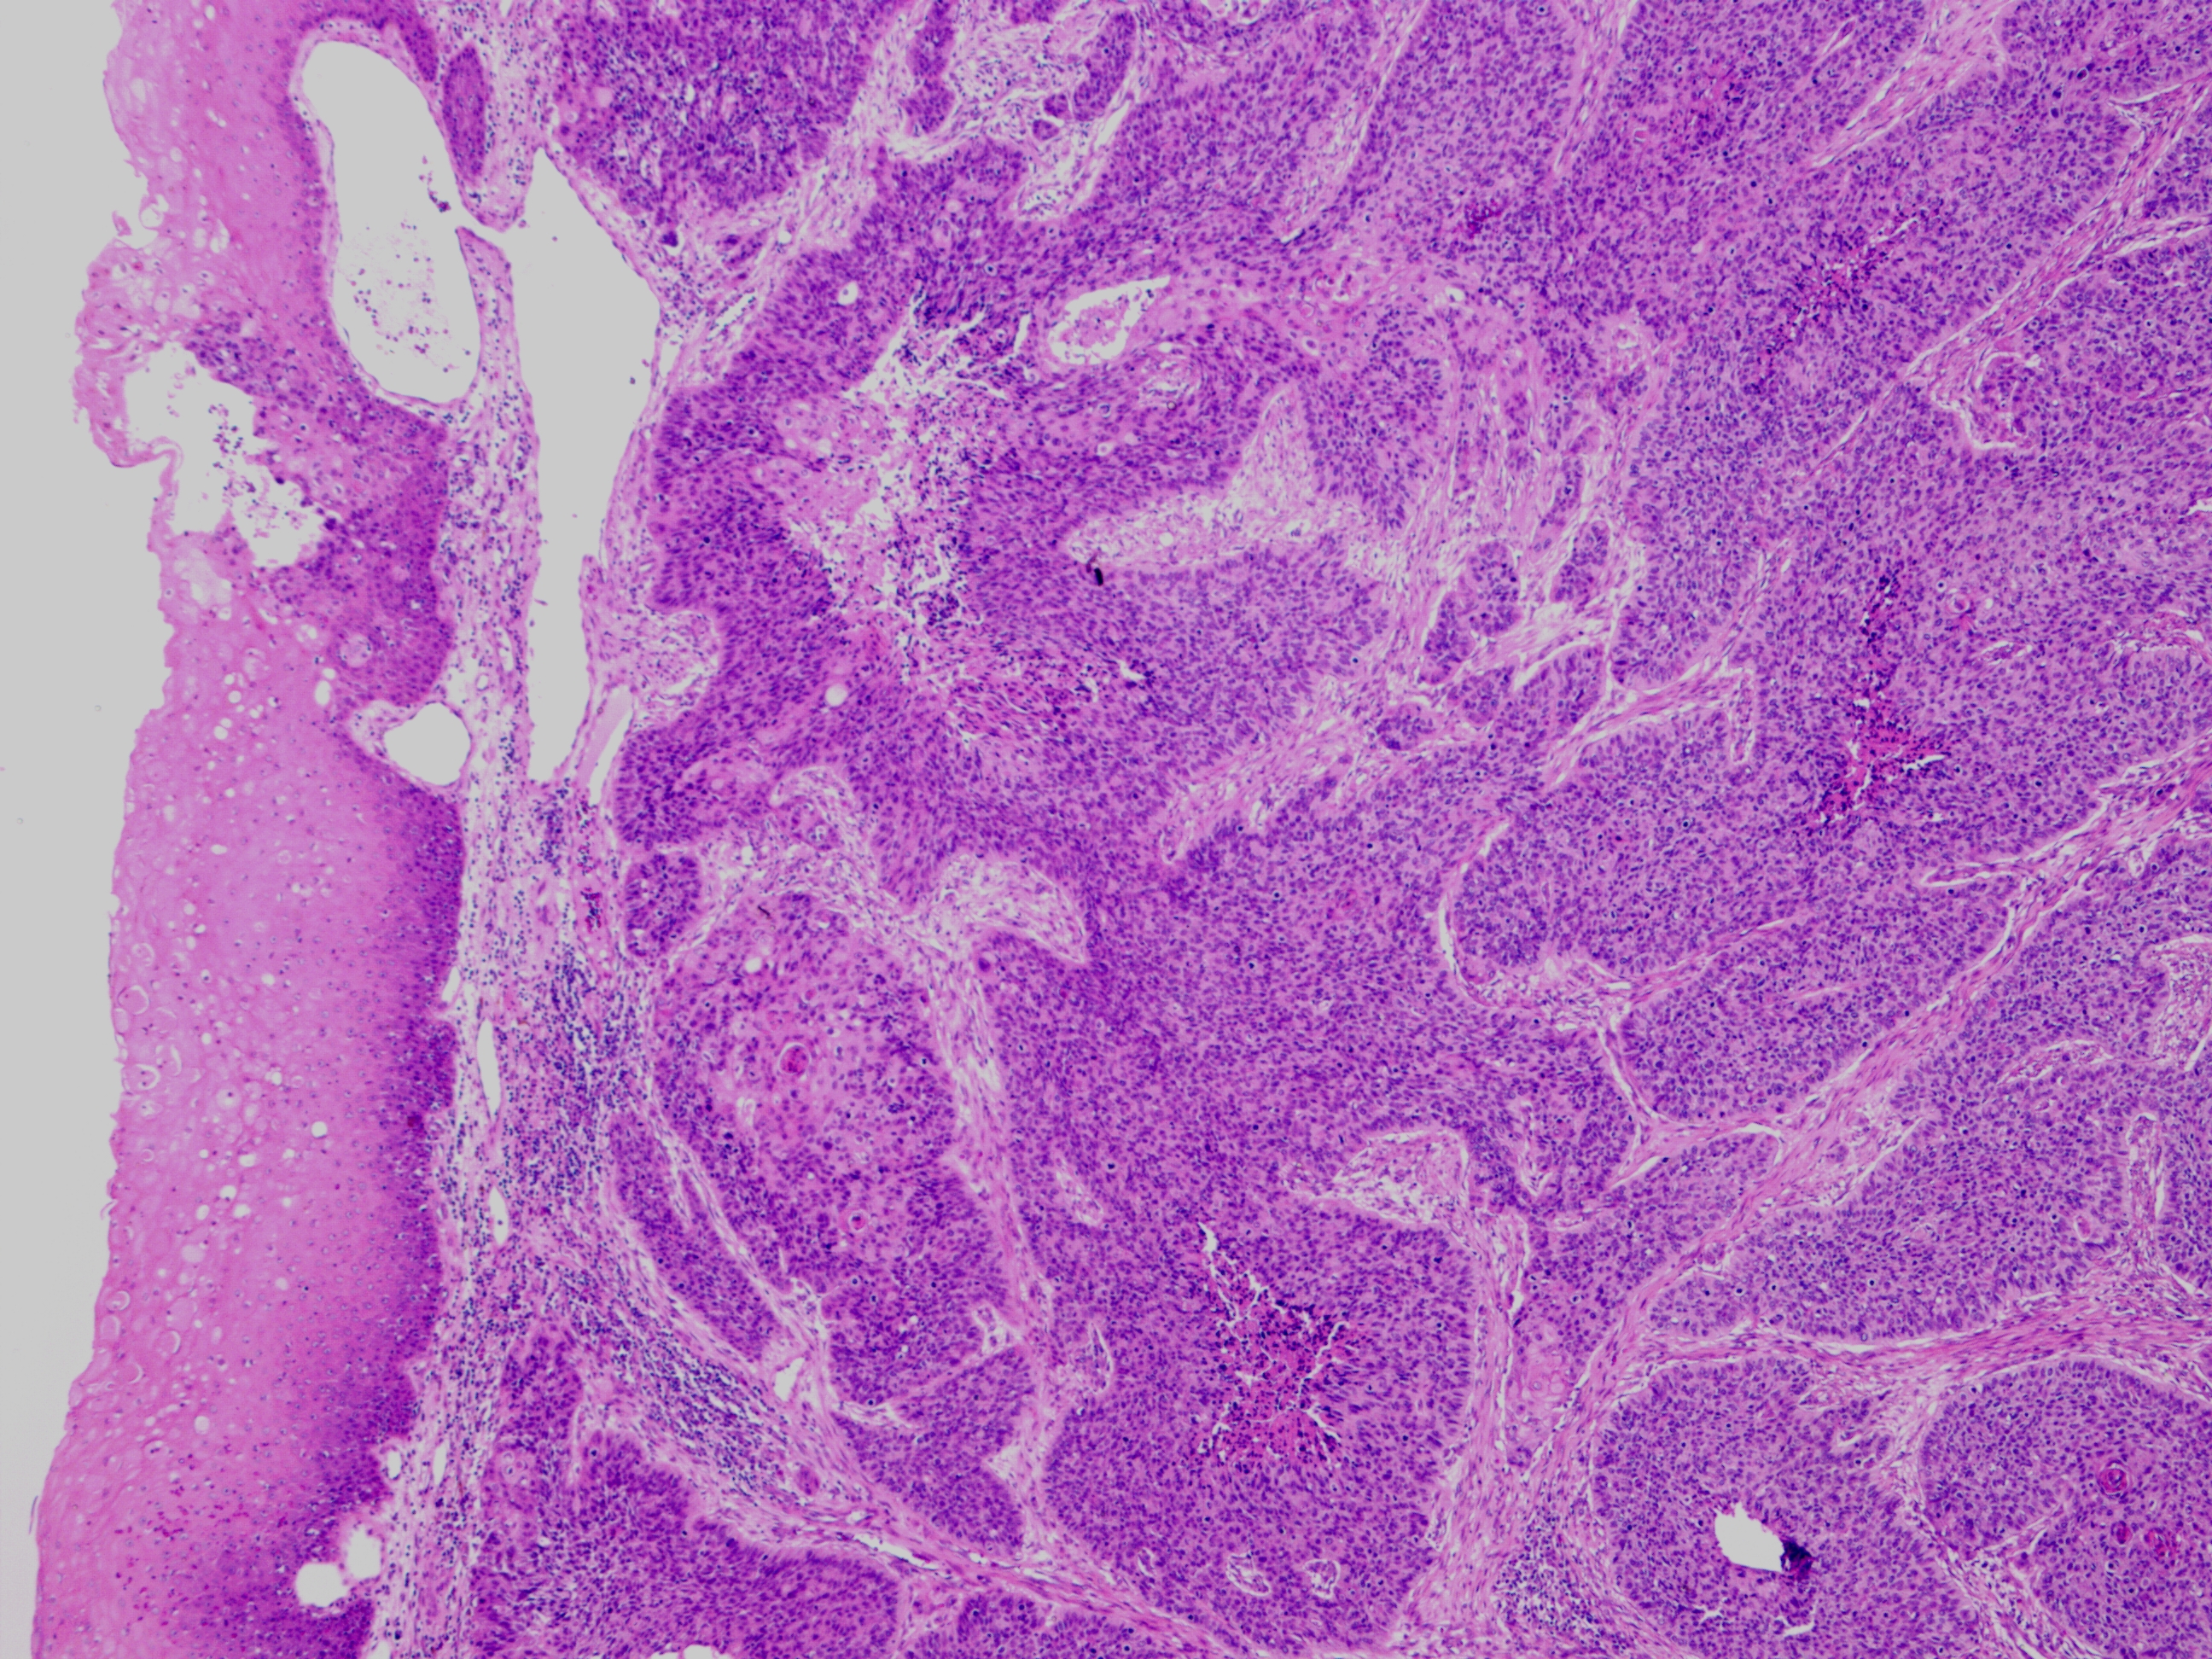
View 1: original magnification ×40.
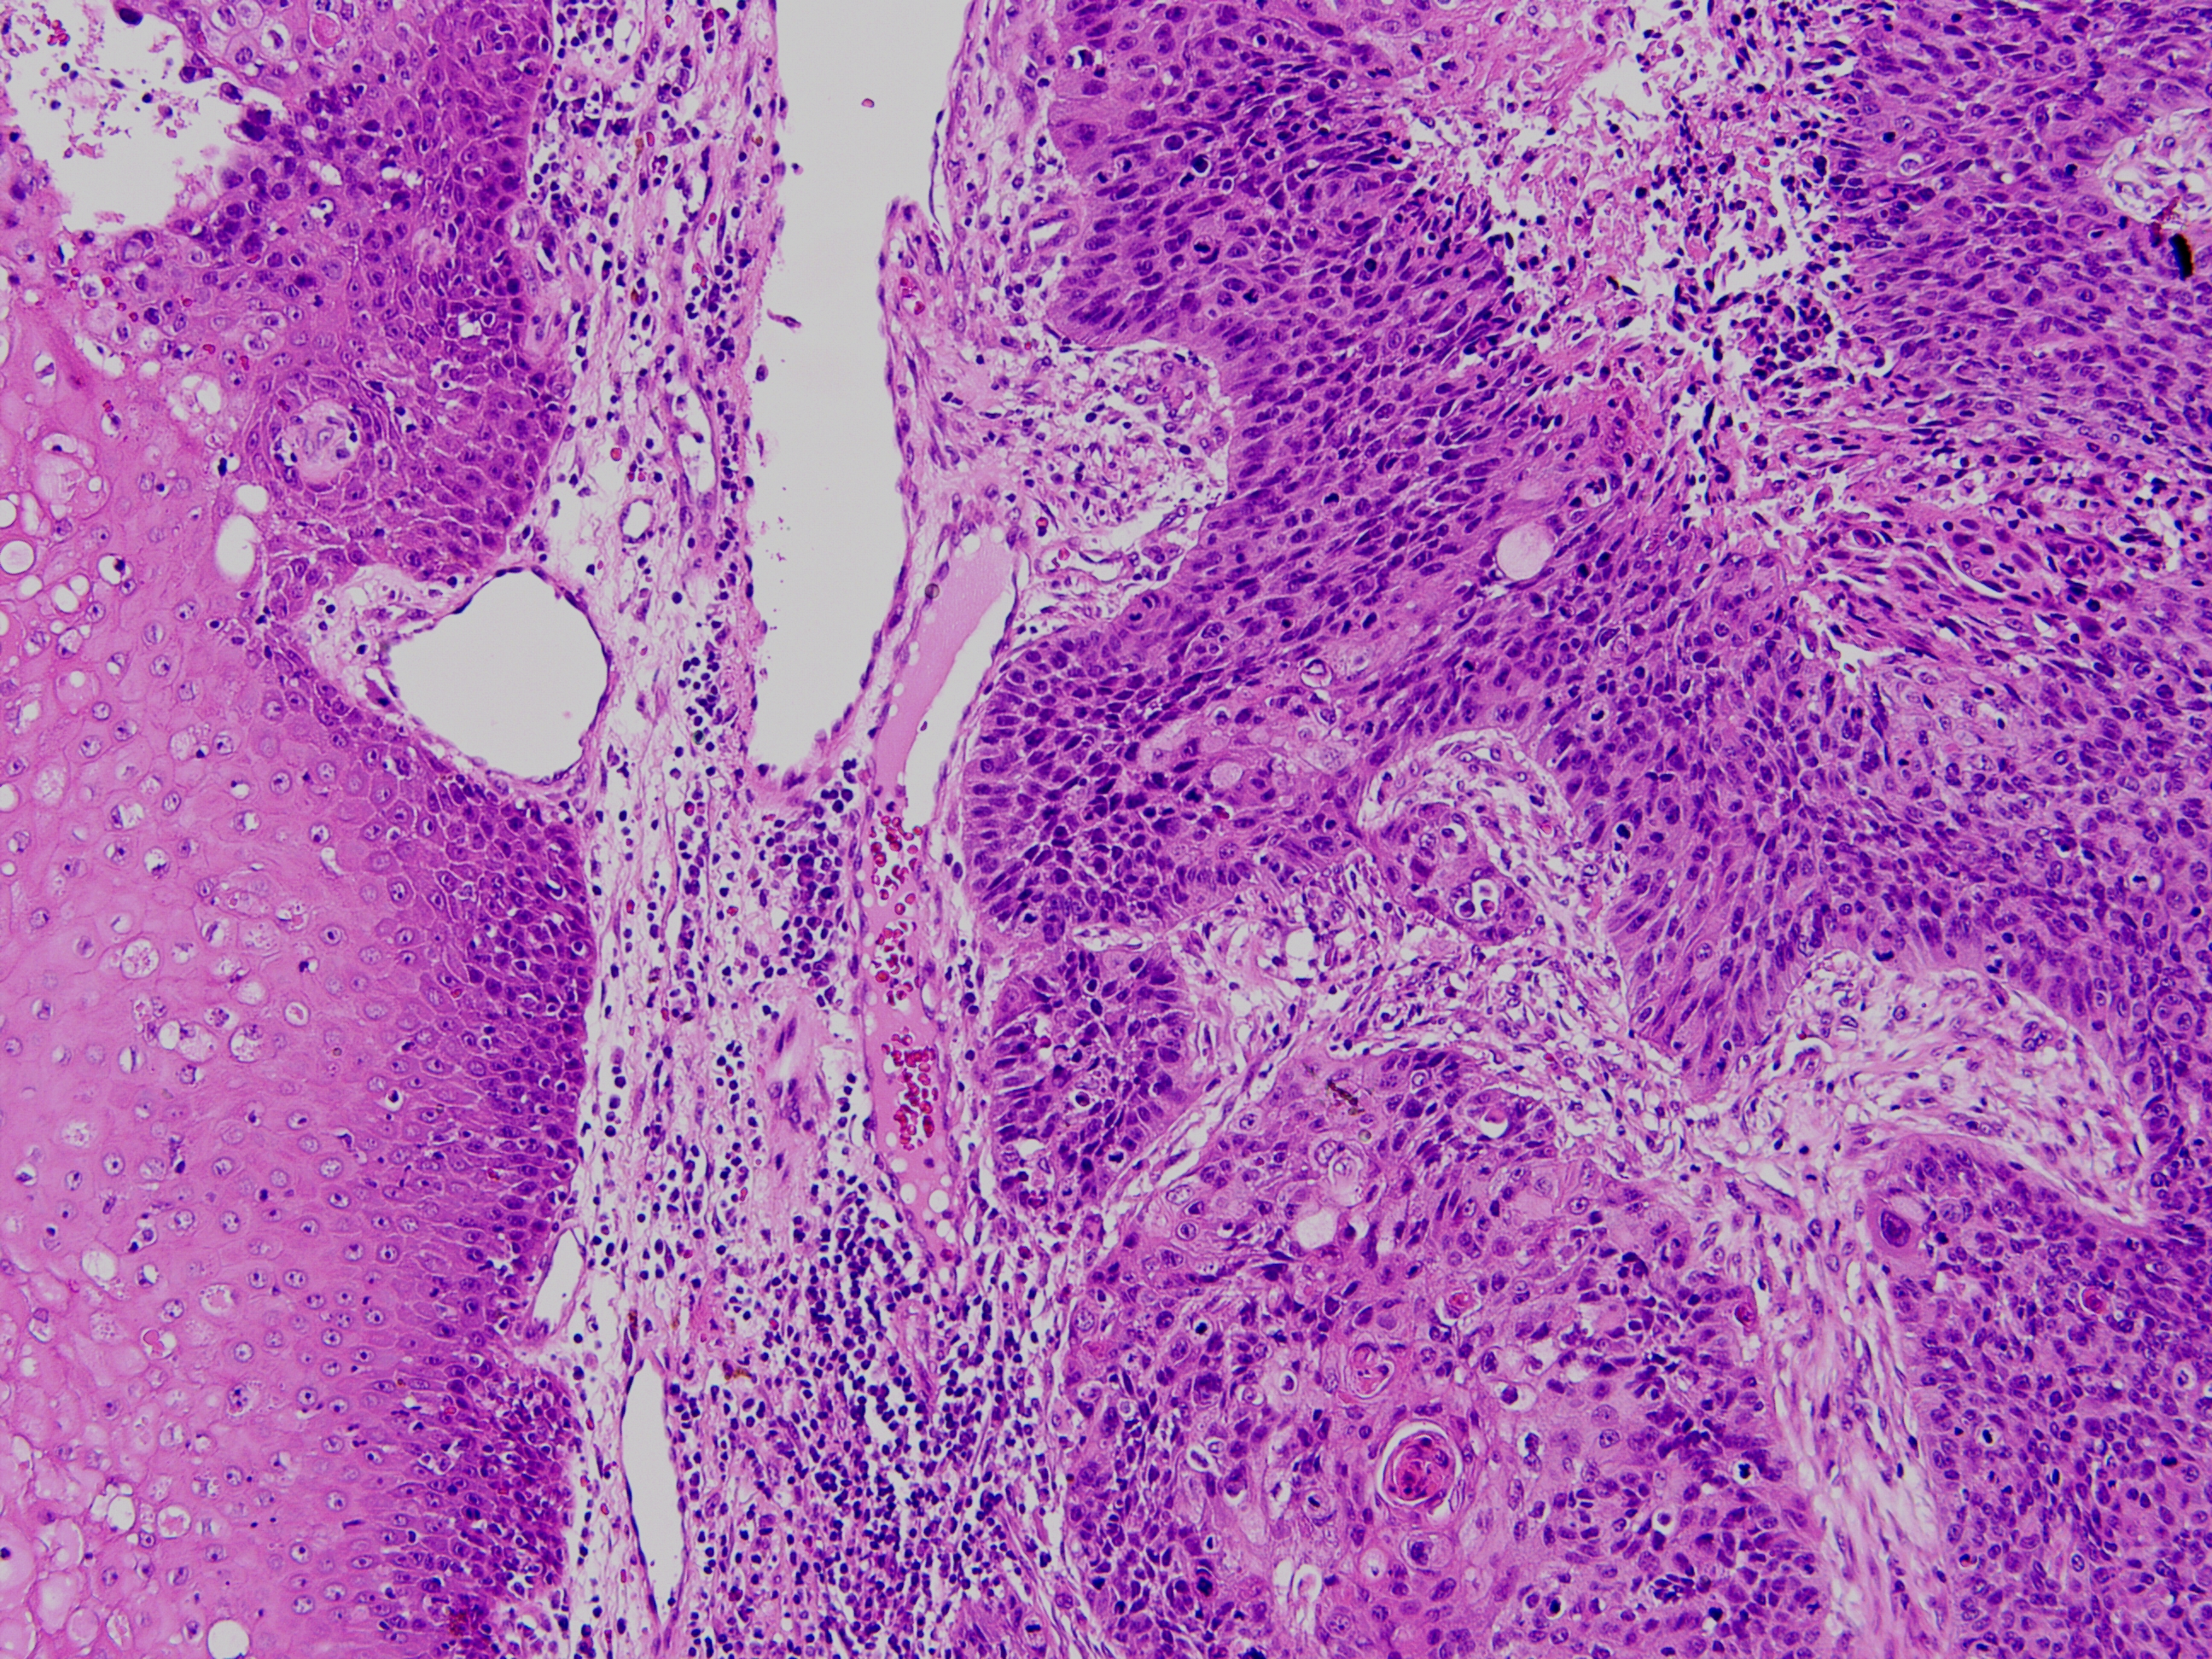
View 2: original magnification ×100.
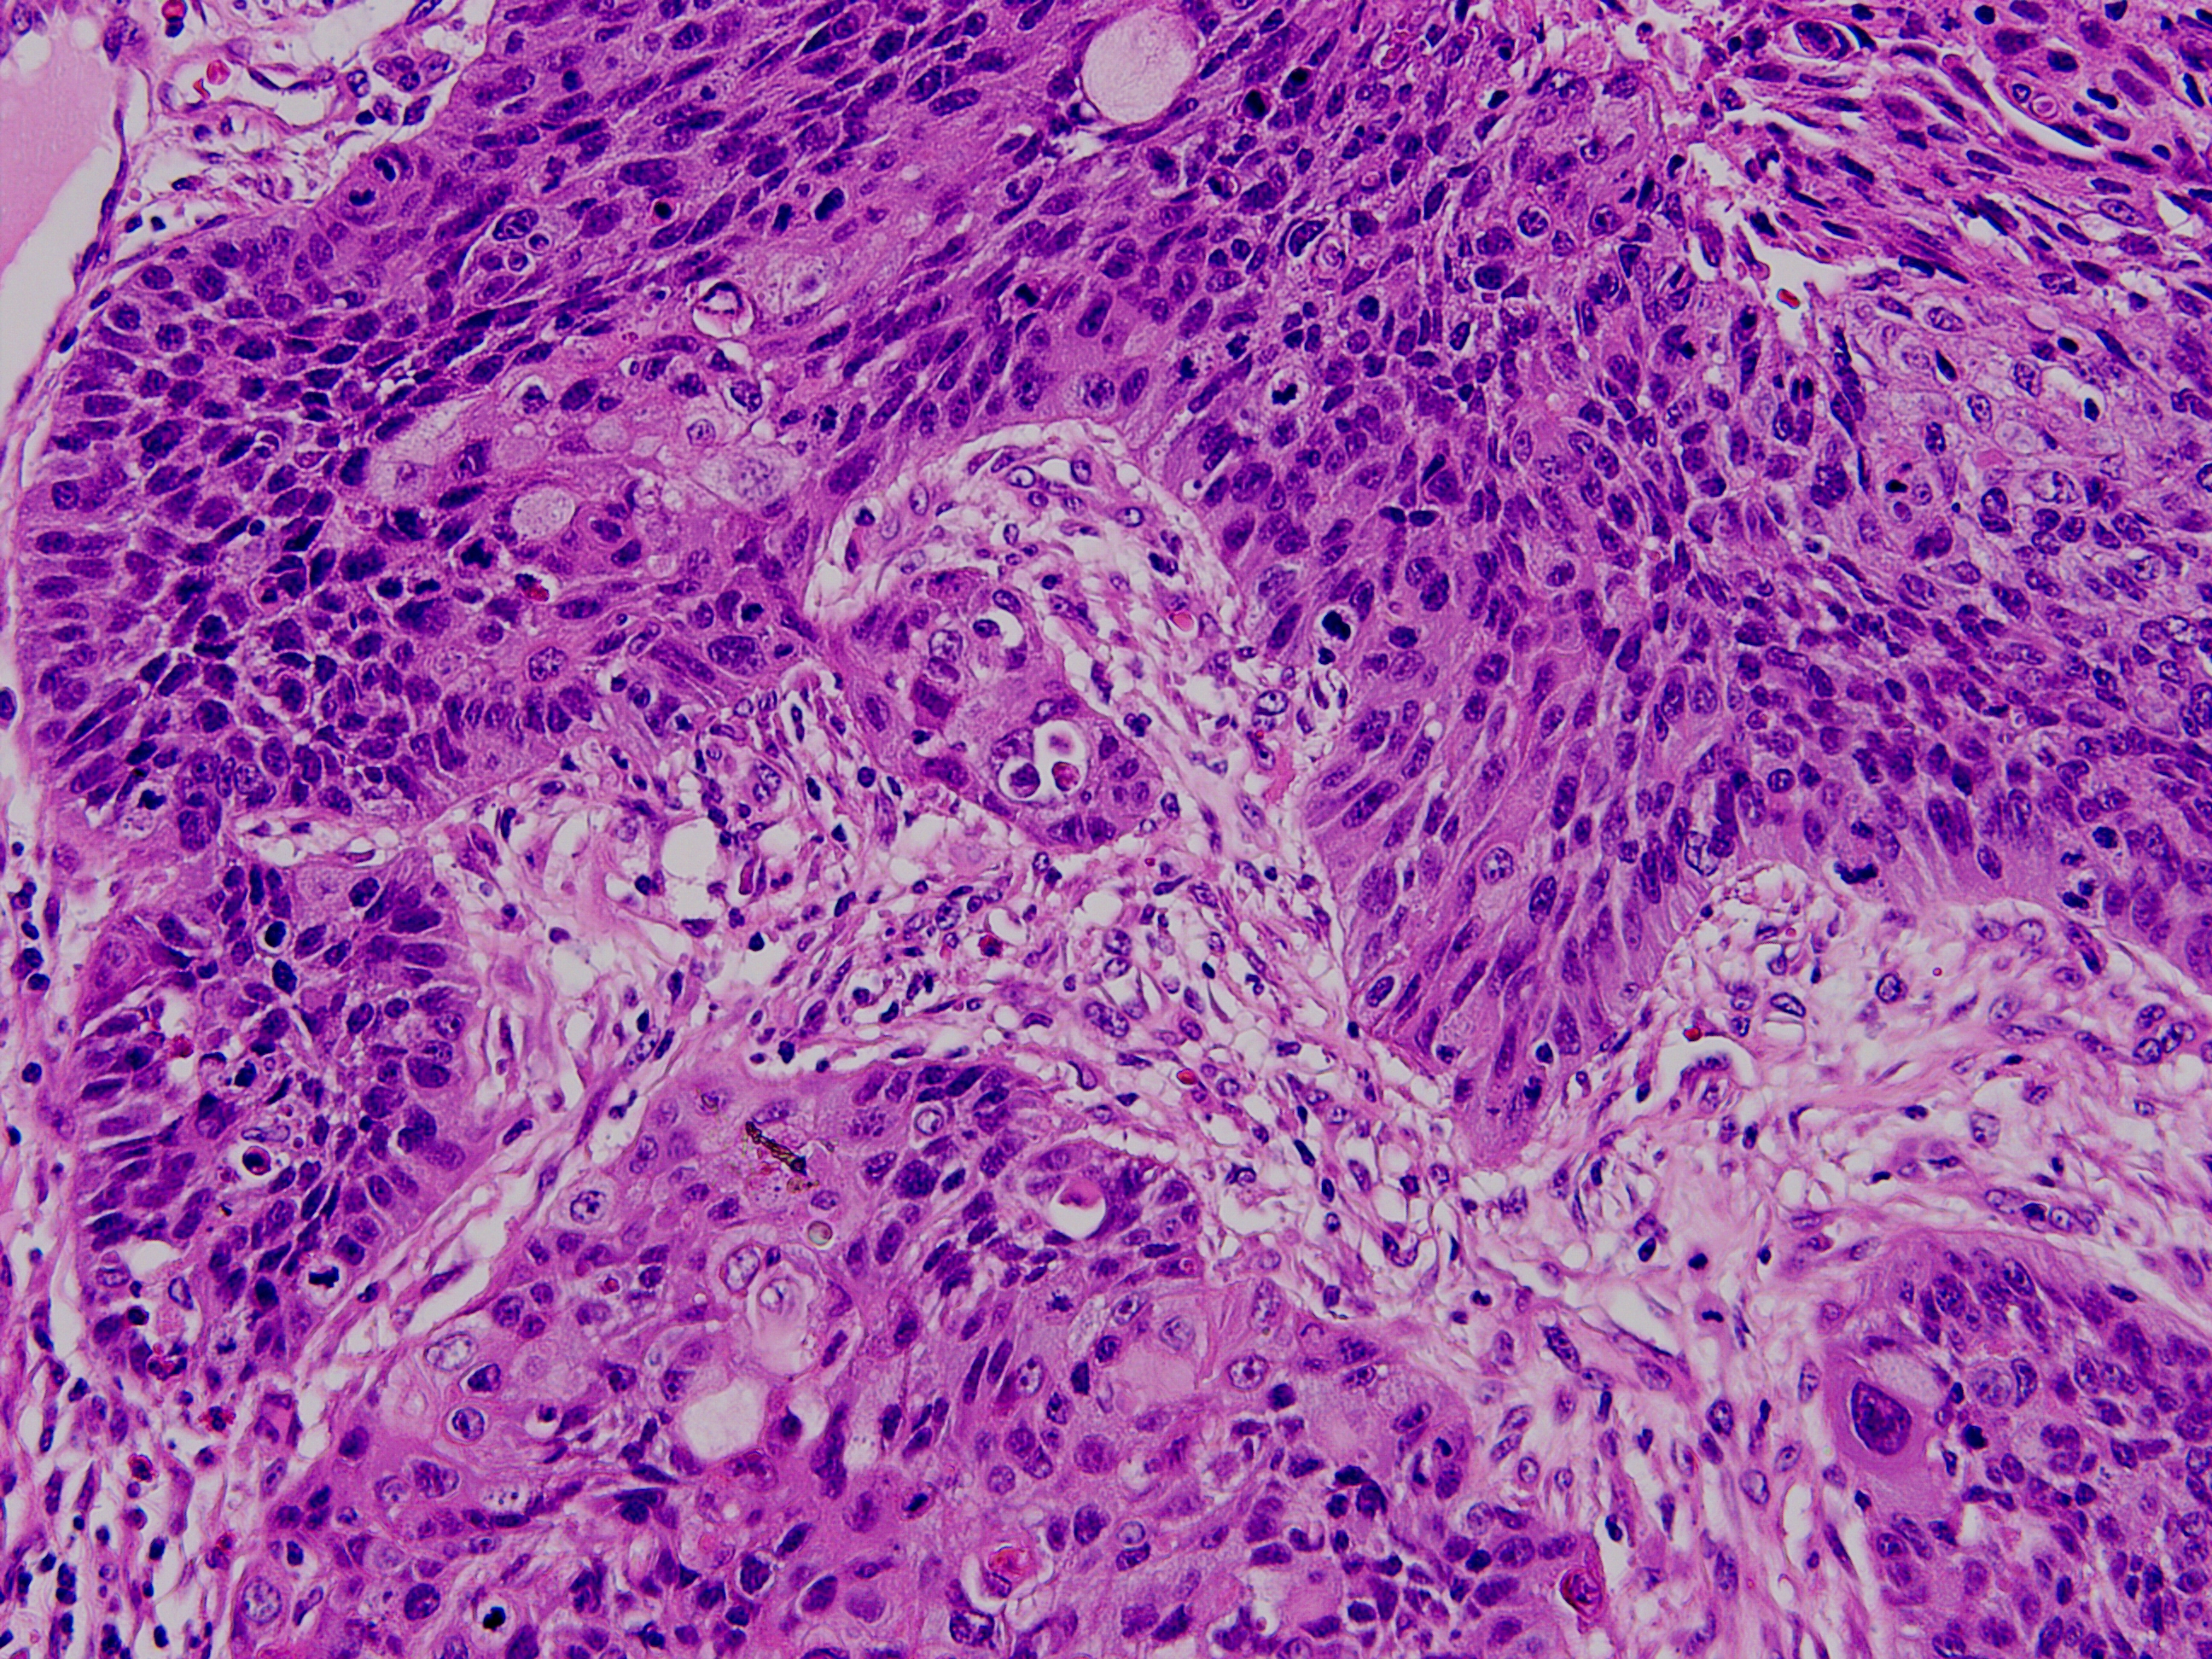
View 3: original magnification ×200.
Light microscopy, hematoxylin and eosin stain, tissue from the gingiva or jaw. In view is the tumor.
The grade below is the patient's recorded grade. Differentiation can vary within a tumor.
Pathology gave a diagnosis of oral squamous cell carcinoma, moderately differentiated.